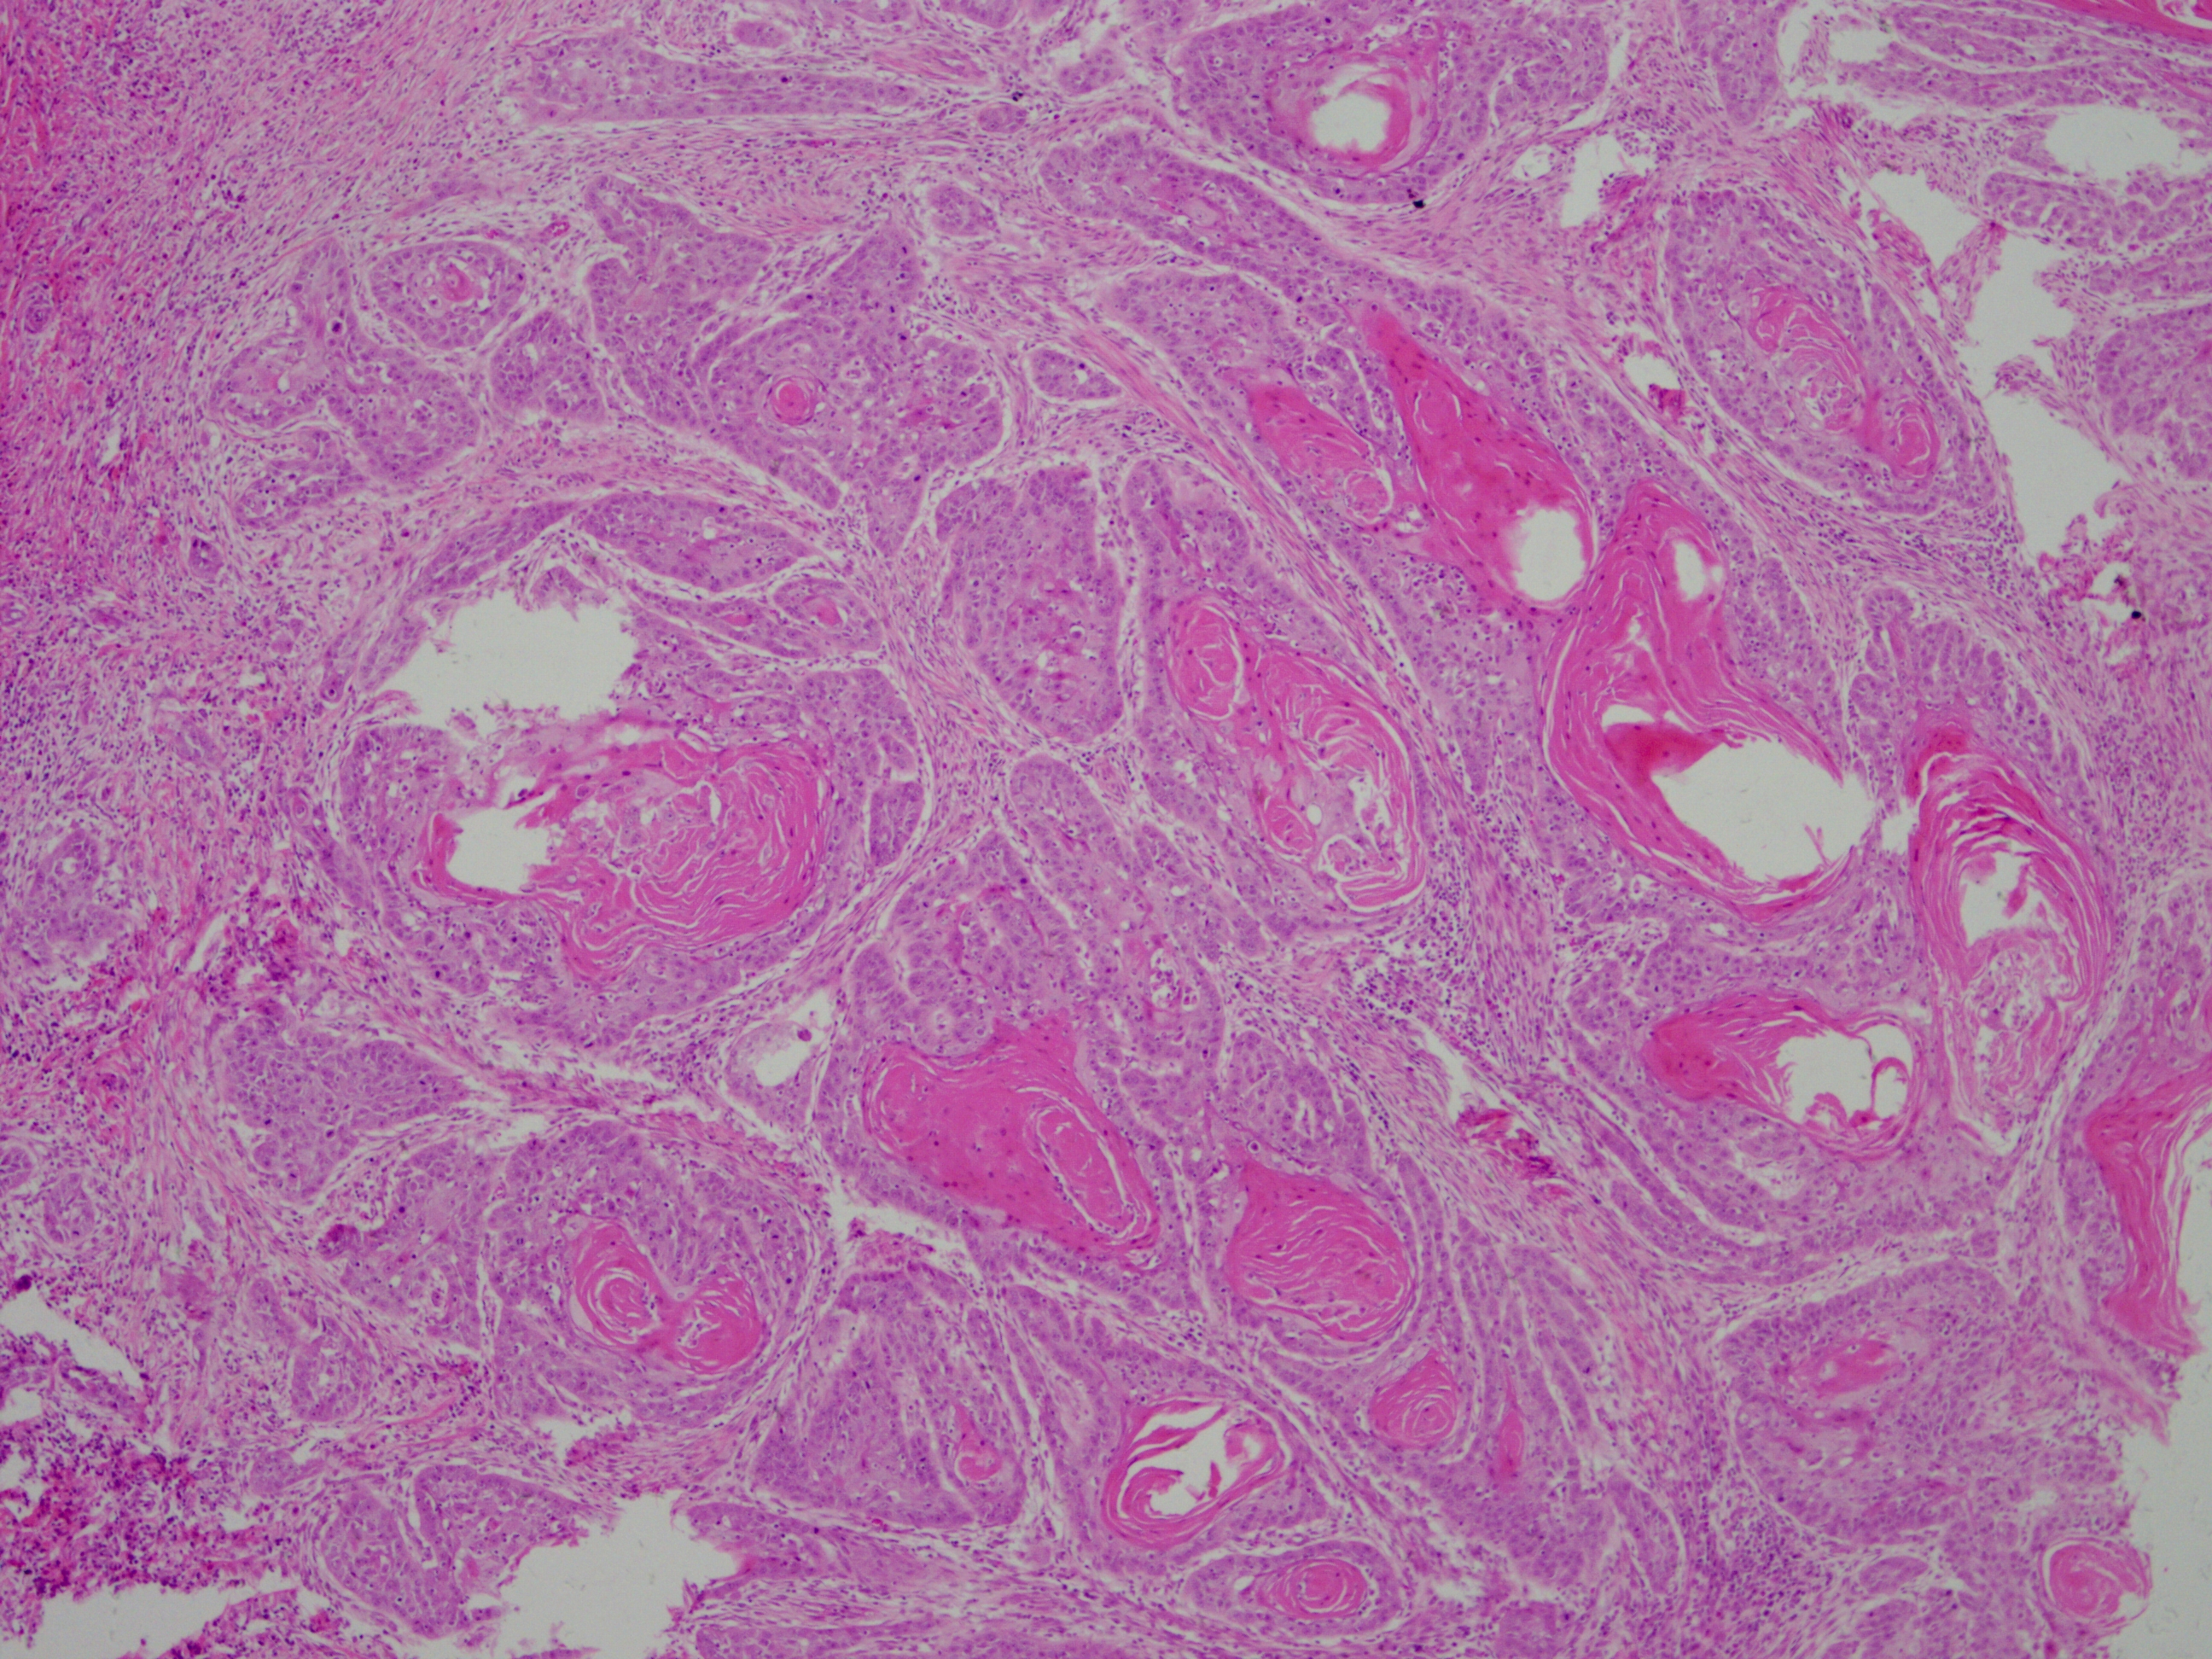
Figure 1. H&E, 4x objective.
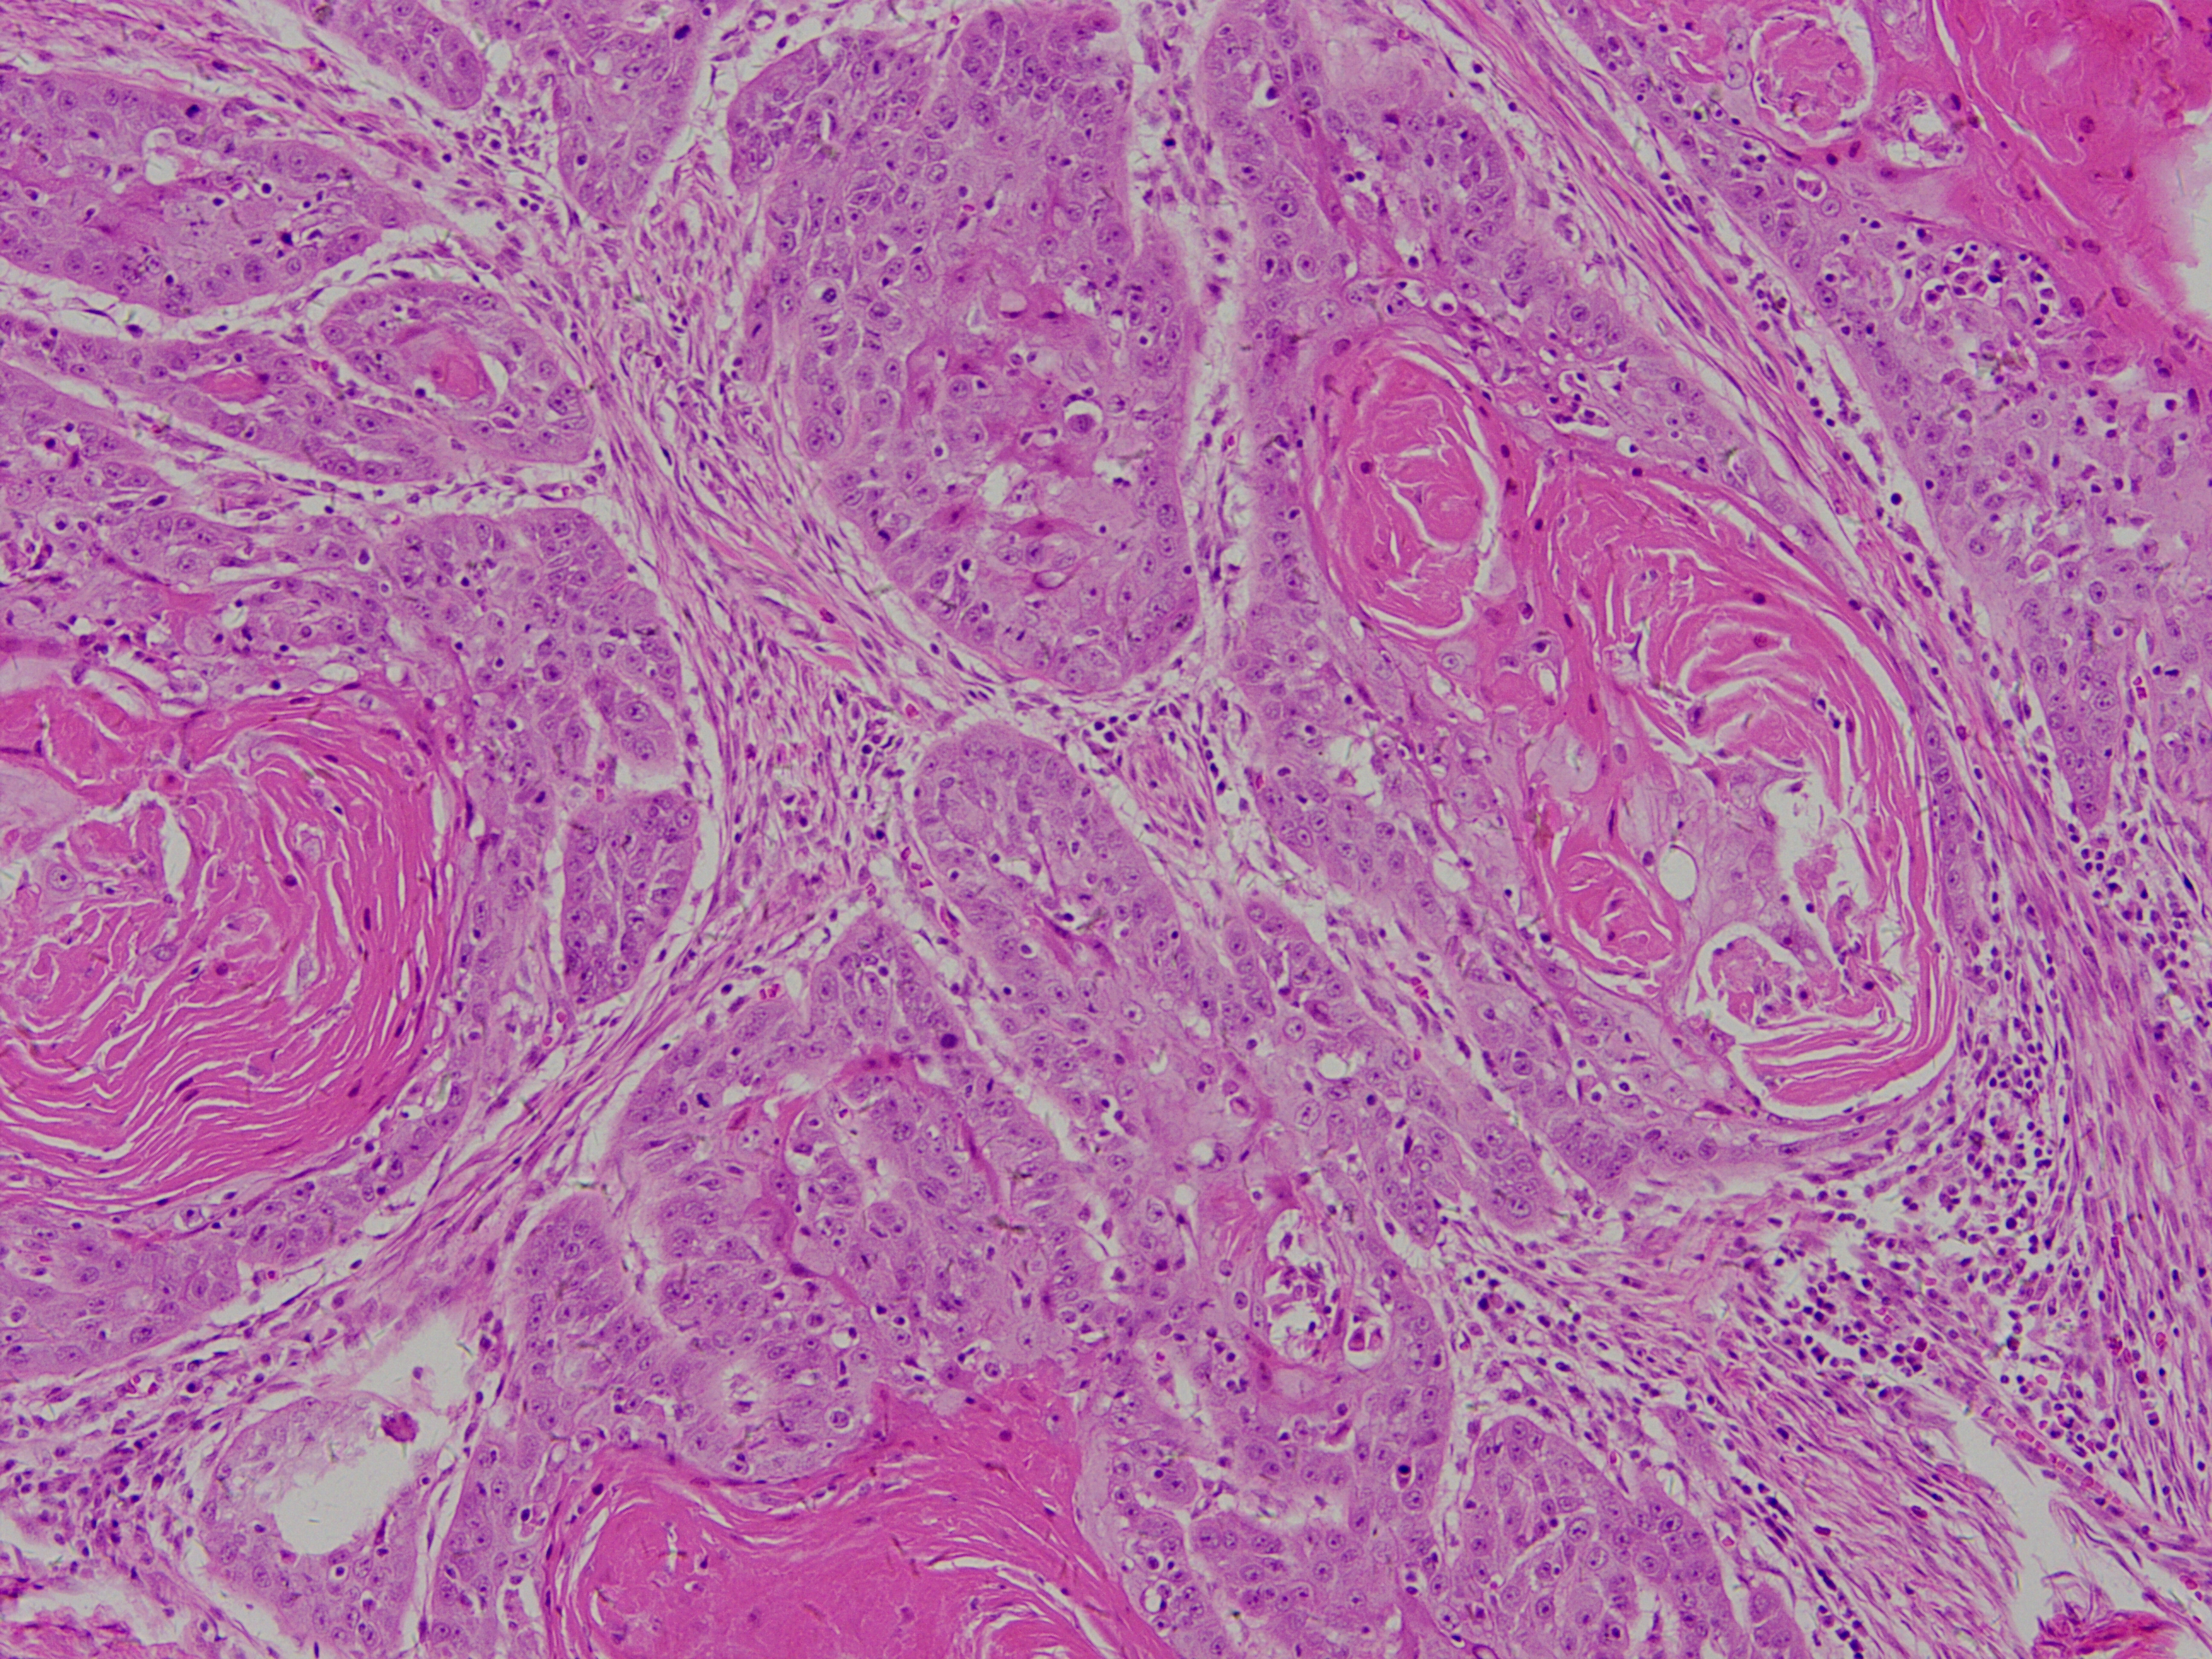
Figure 2. H&E, 10x objective.
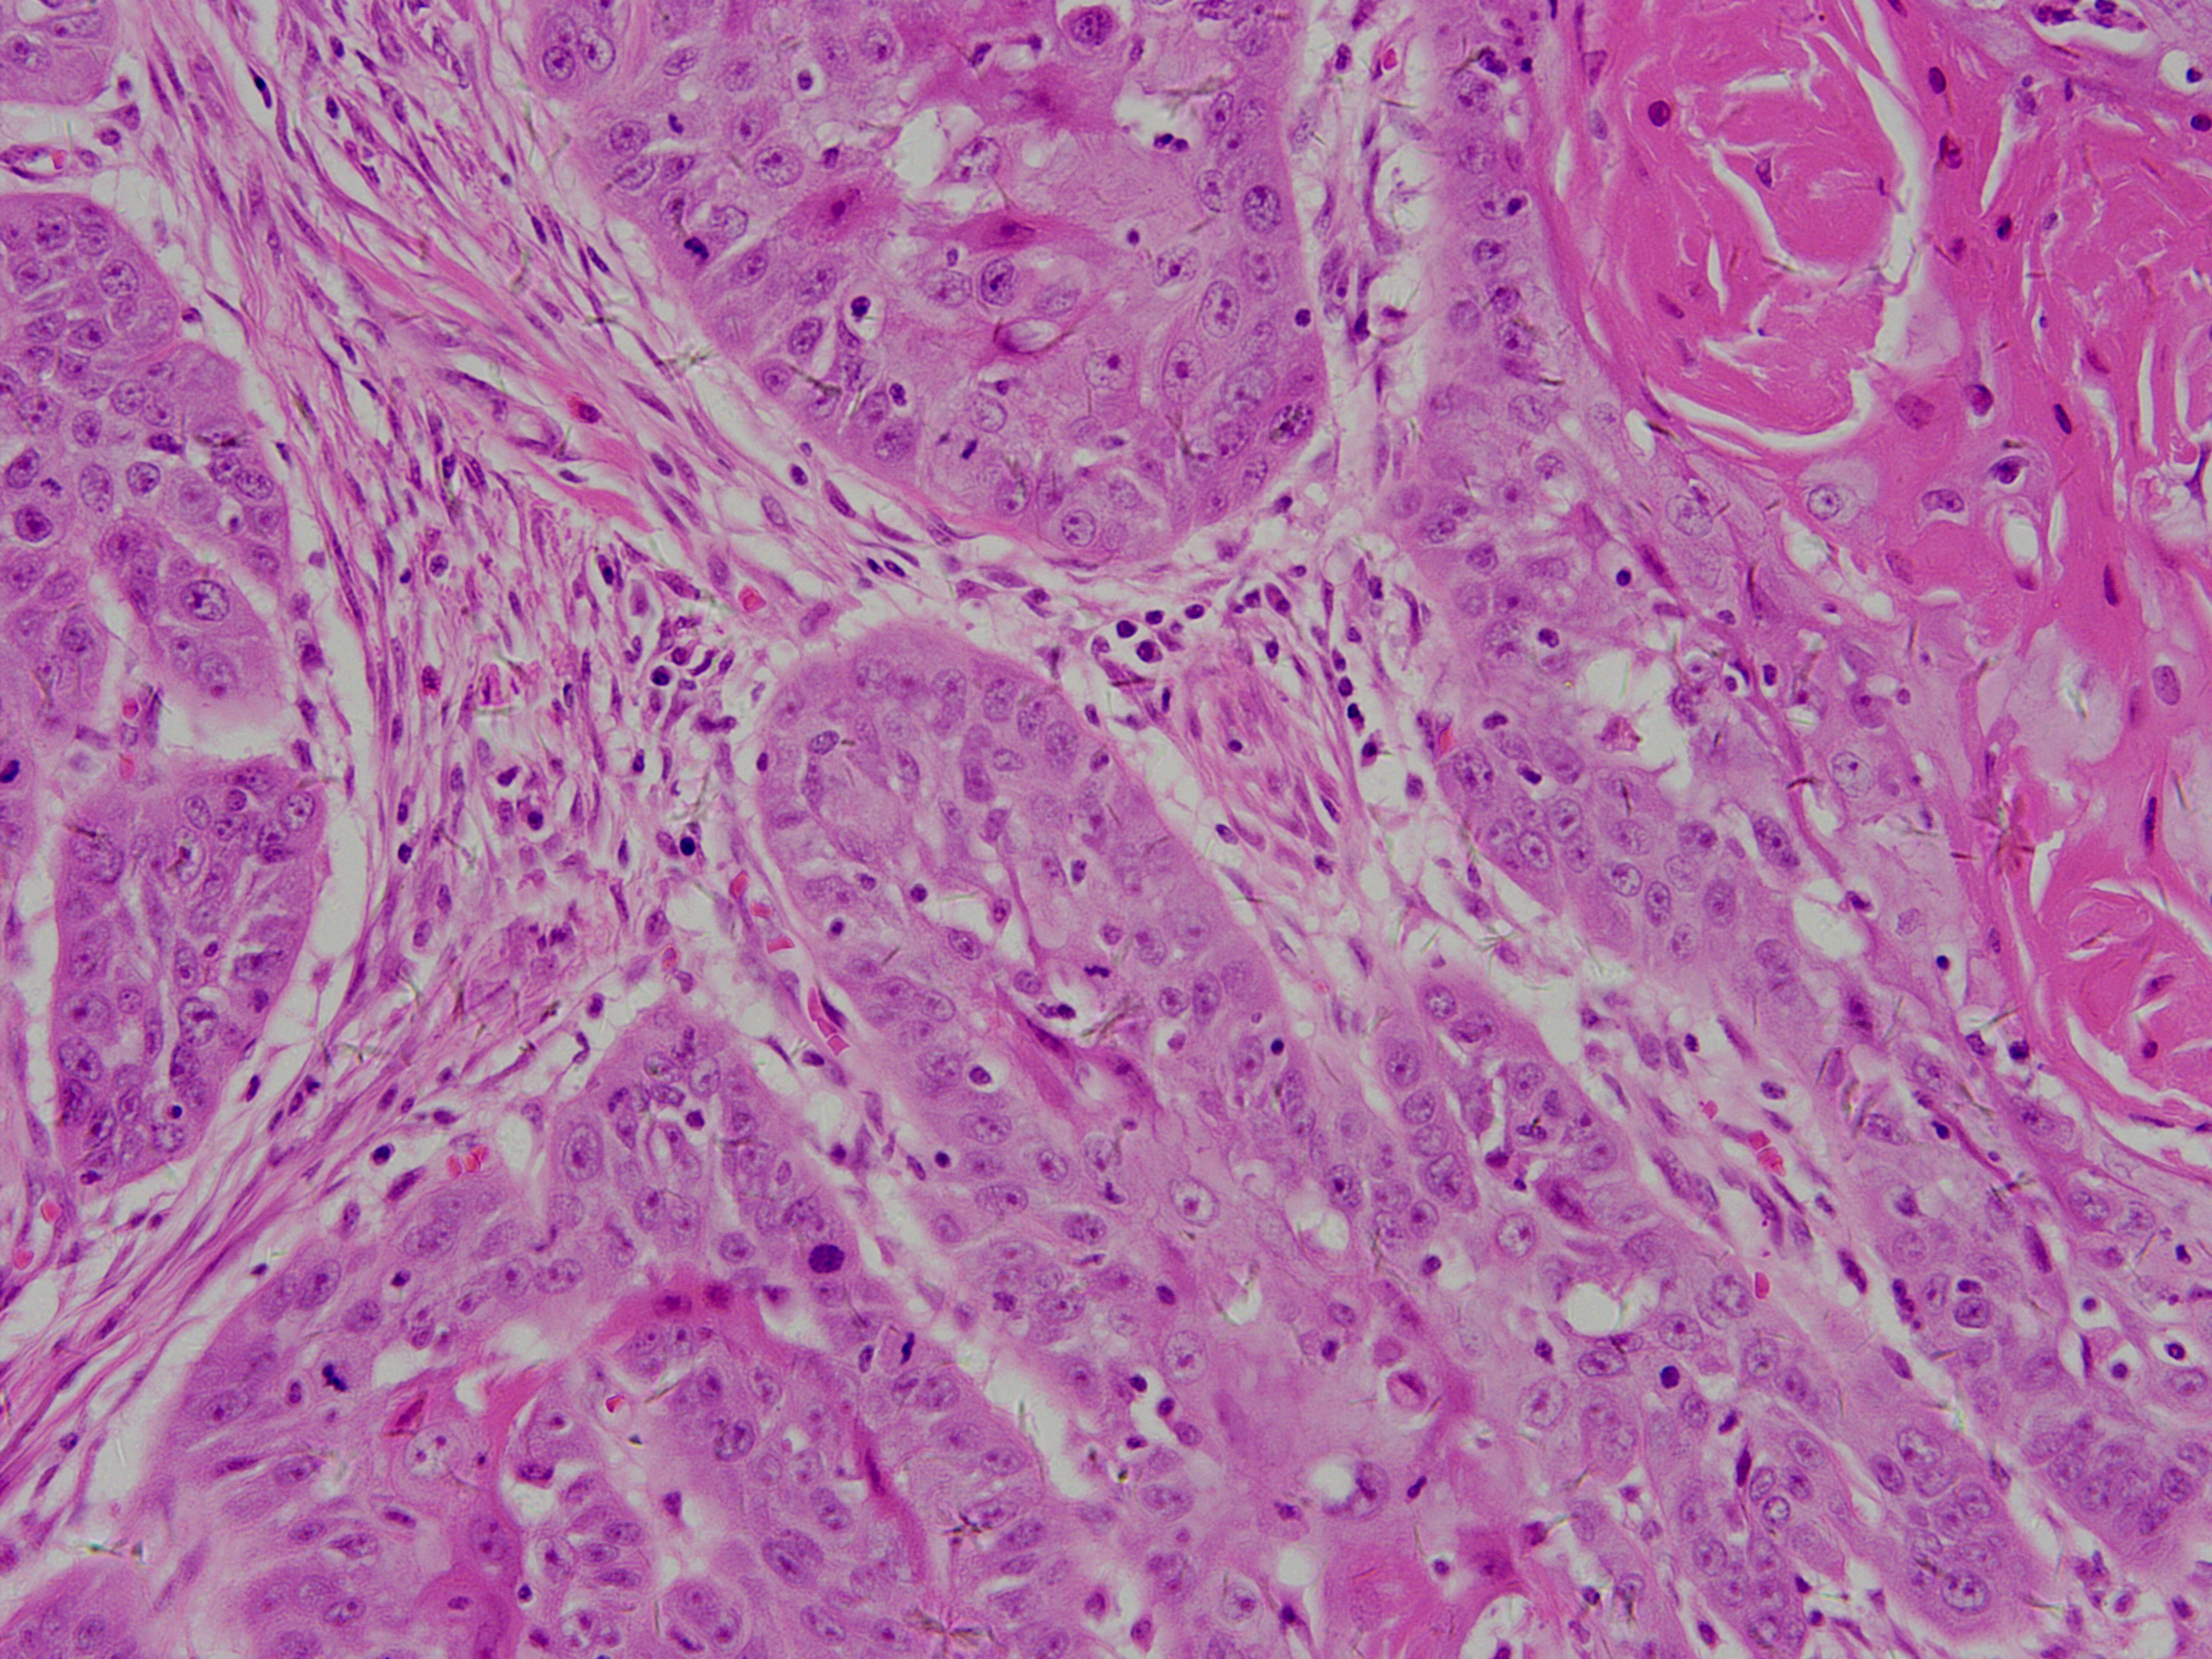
Figure 3. H&E, 20x objective.
H&E-stained tissue from a patient who had surgery for a lesion of the gingiva or jaw. The photos show the center of the lesion.
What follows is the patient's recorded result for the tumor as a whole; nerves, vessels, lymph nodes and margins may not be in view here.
The patient's tumor was reported as squamous cell carcinoma (SCC), well differentiated. There is no record of perineural invasion, intravascular tumor emboli or metastasis to head and neck lymph nodes. The resection margin was negative.